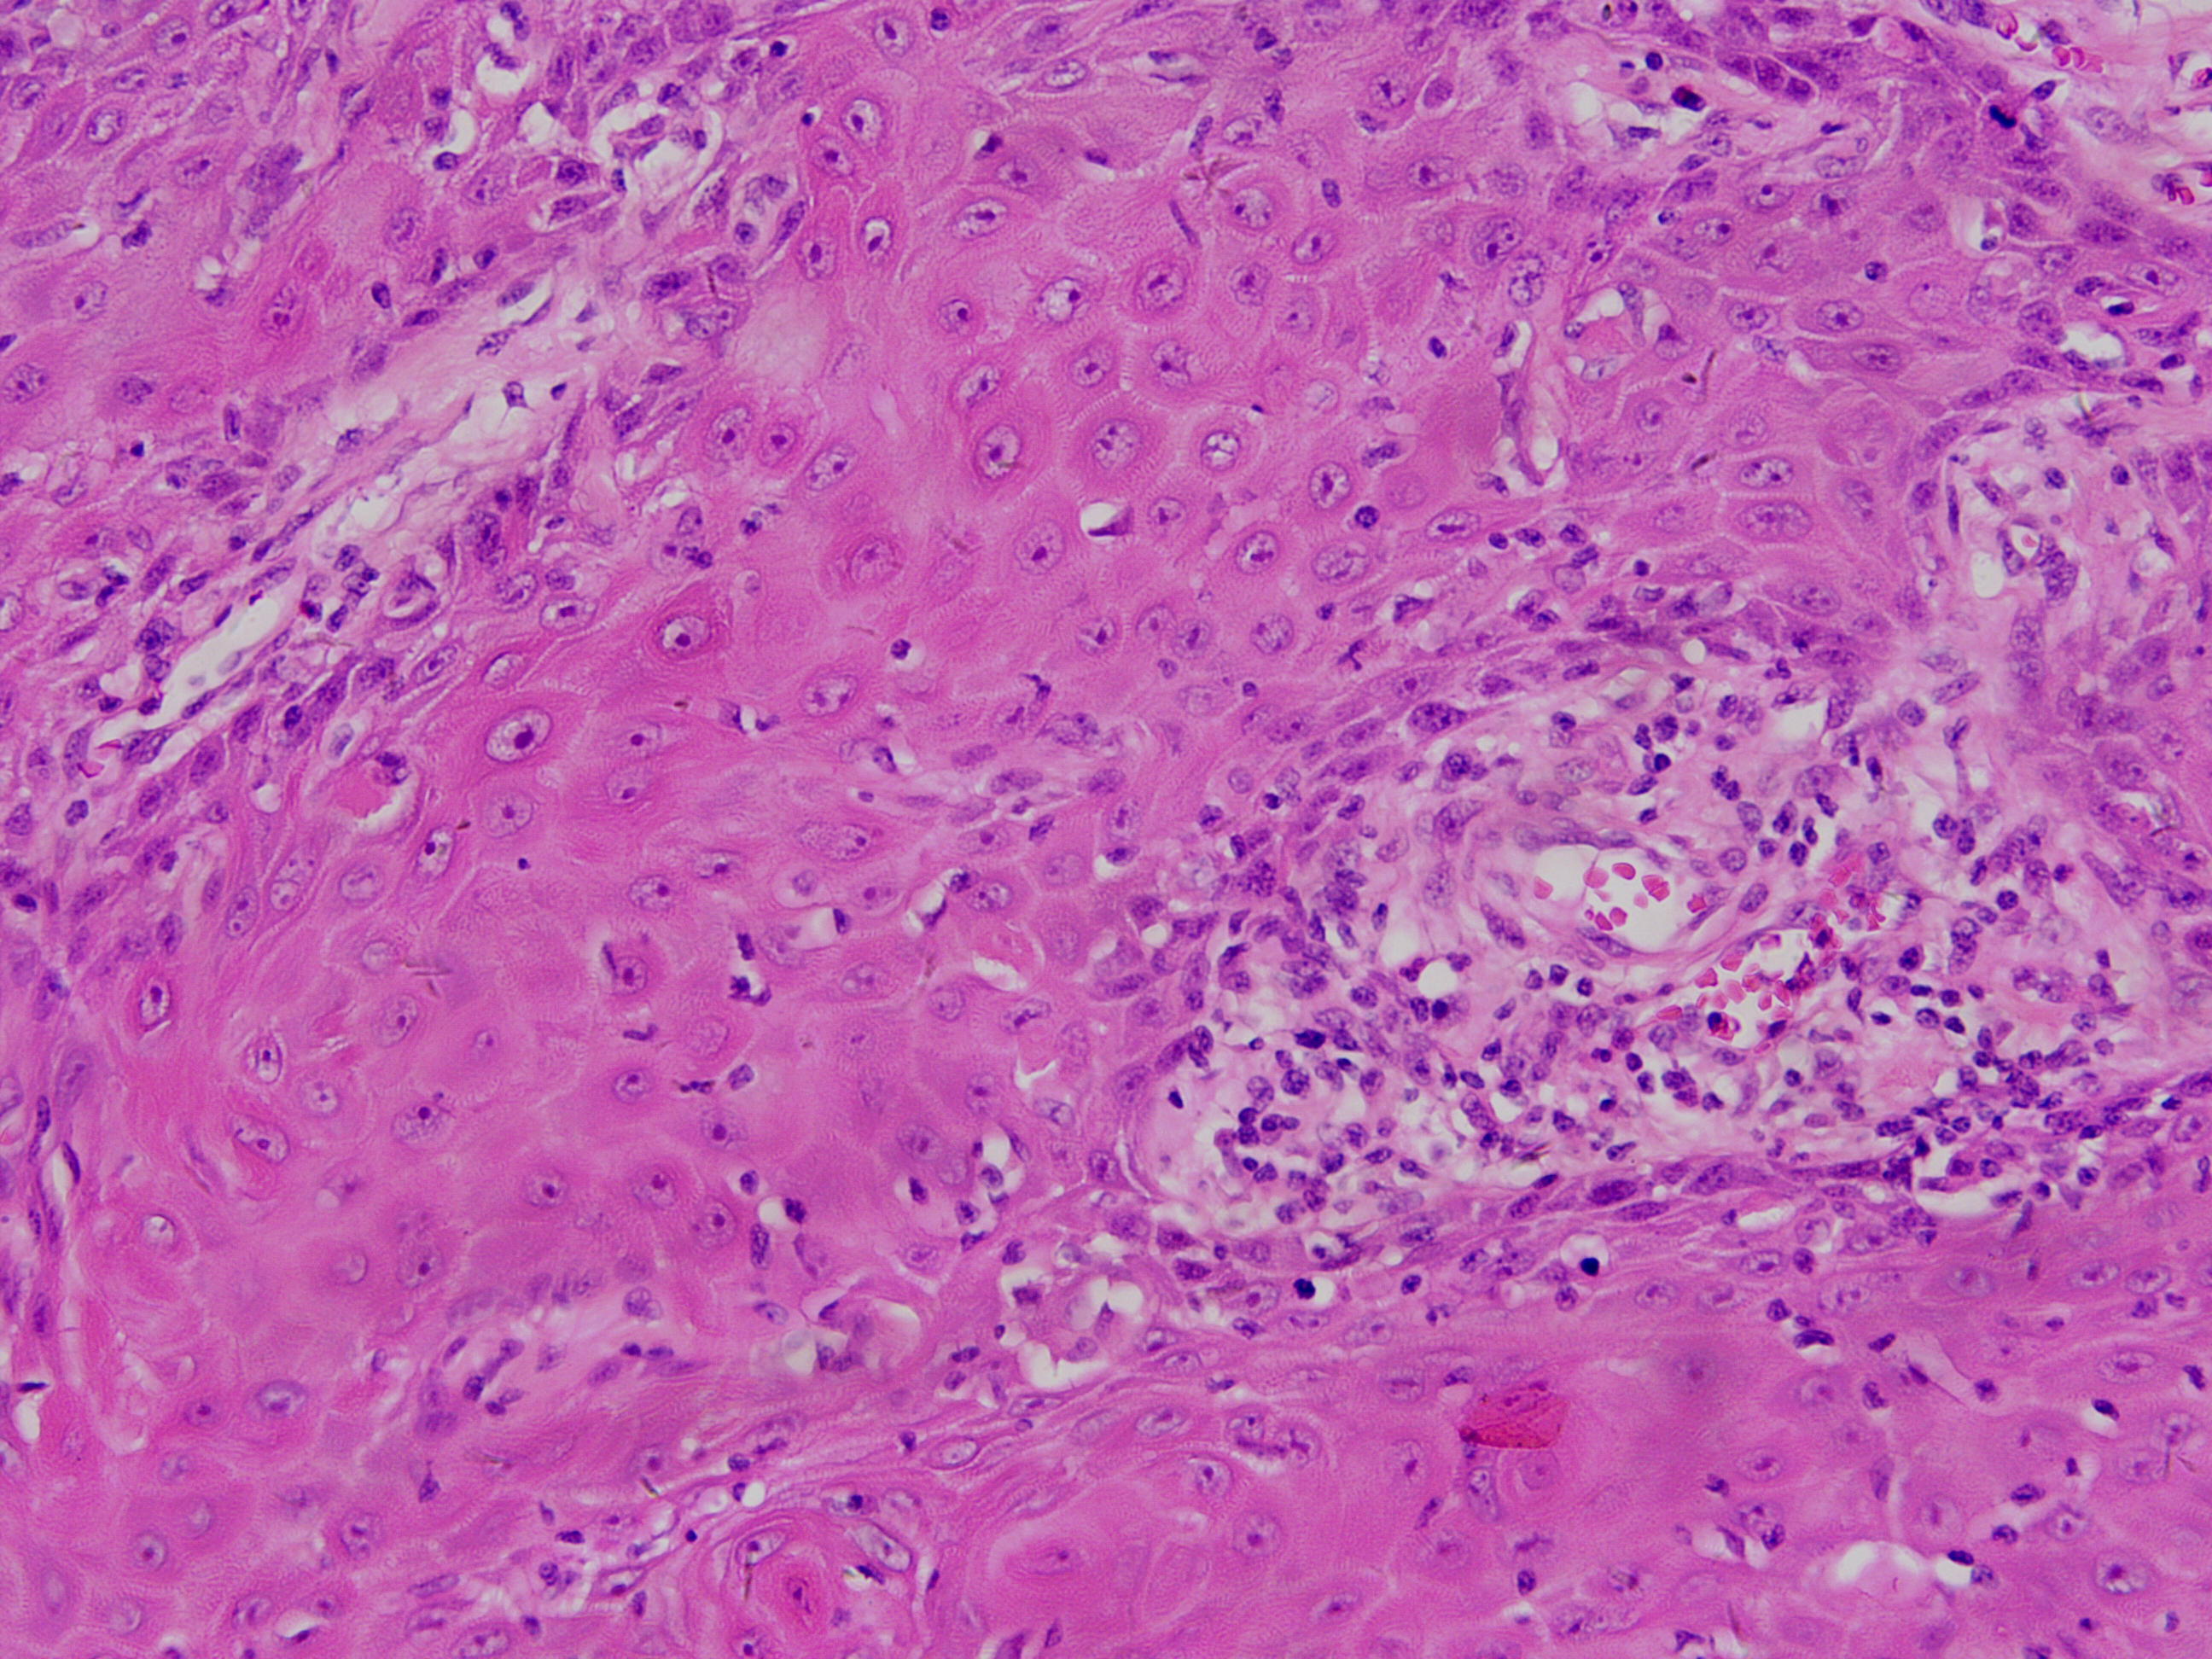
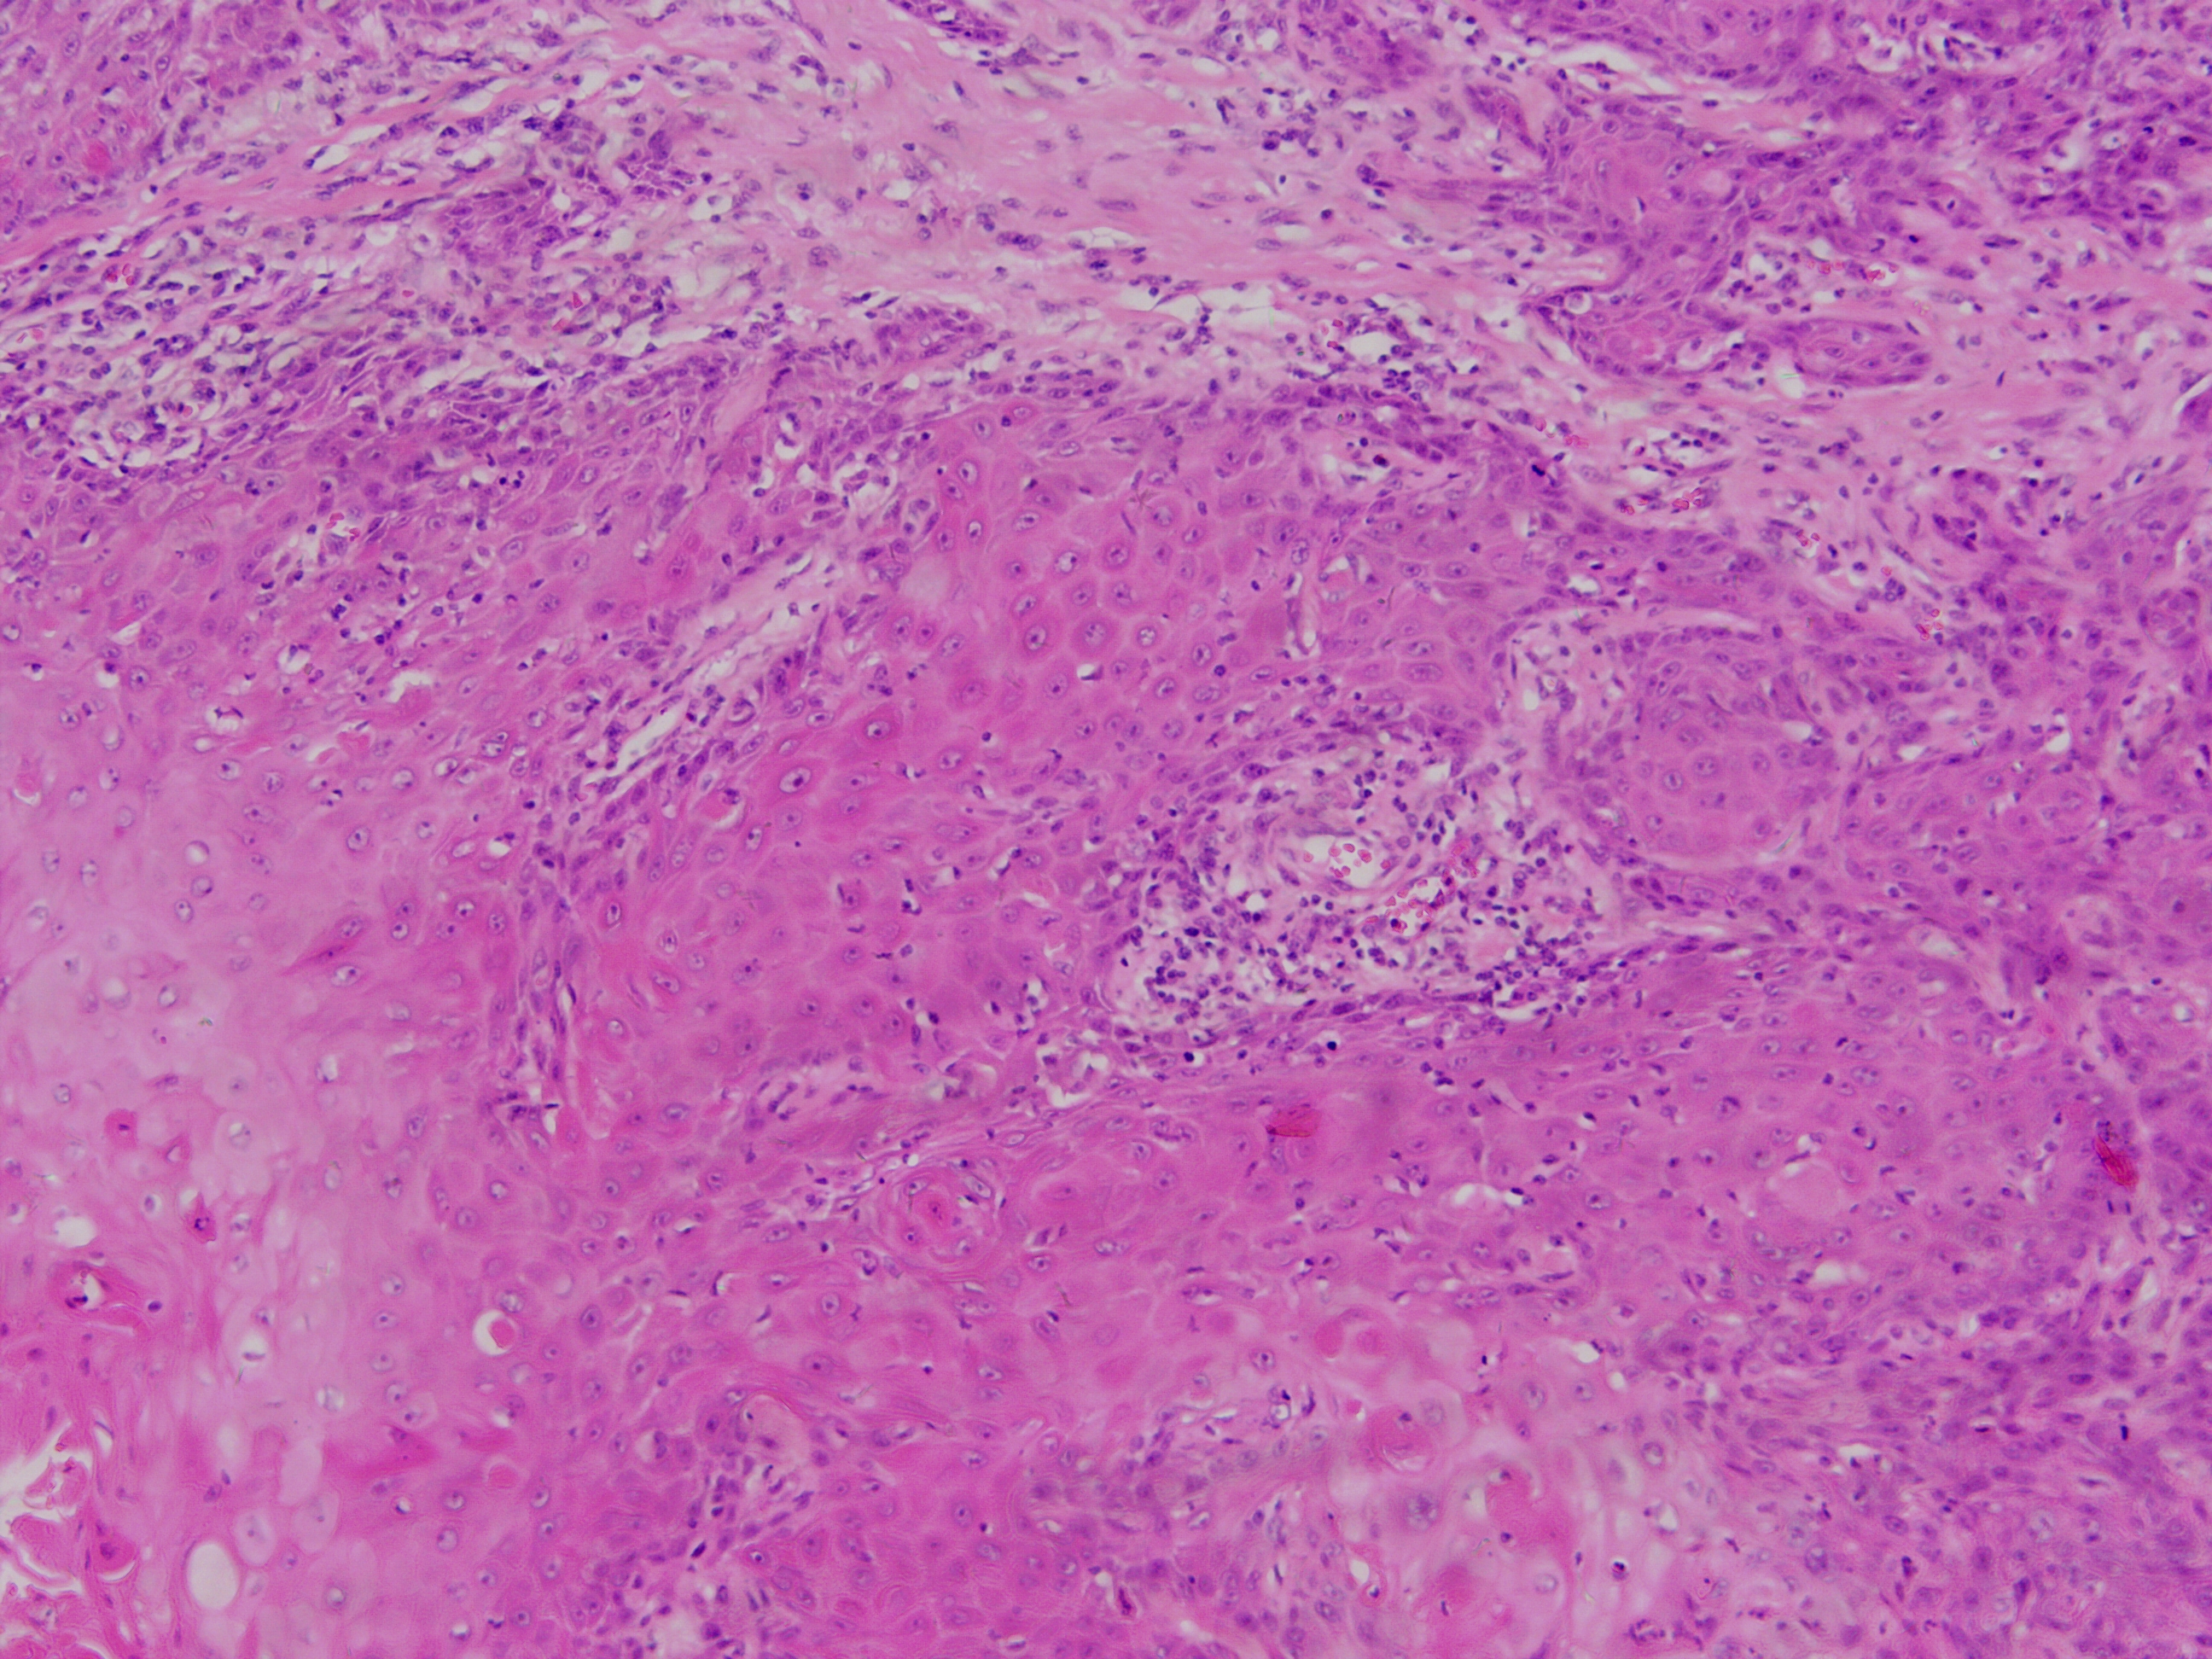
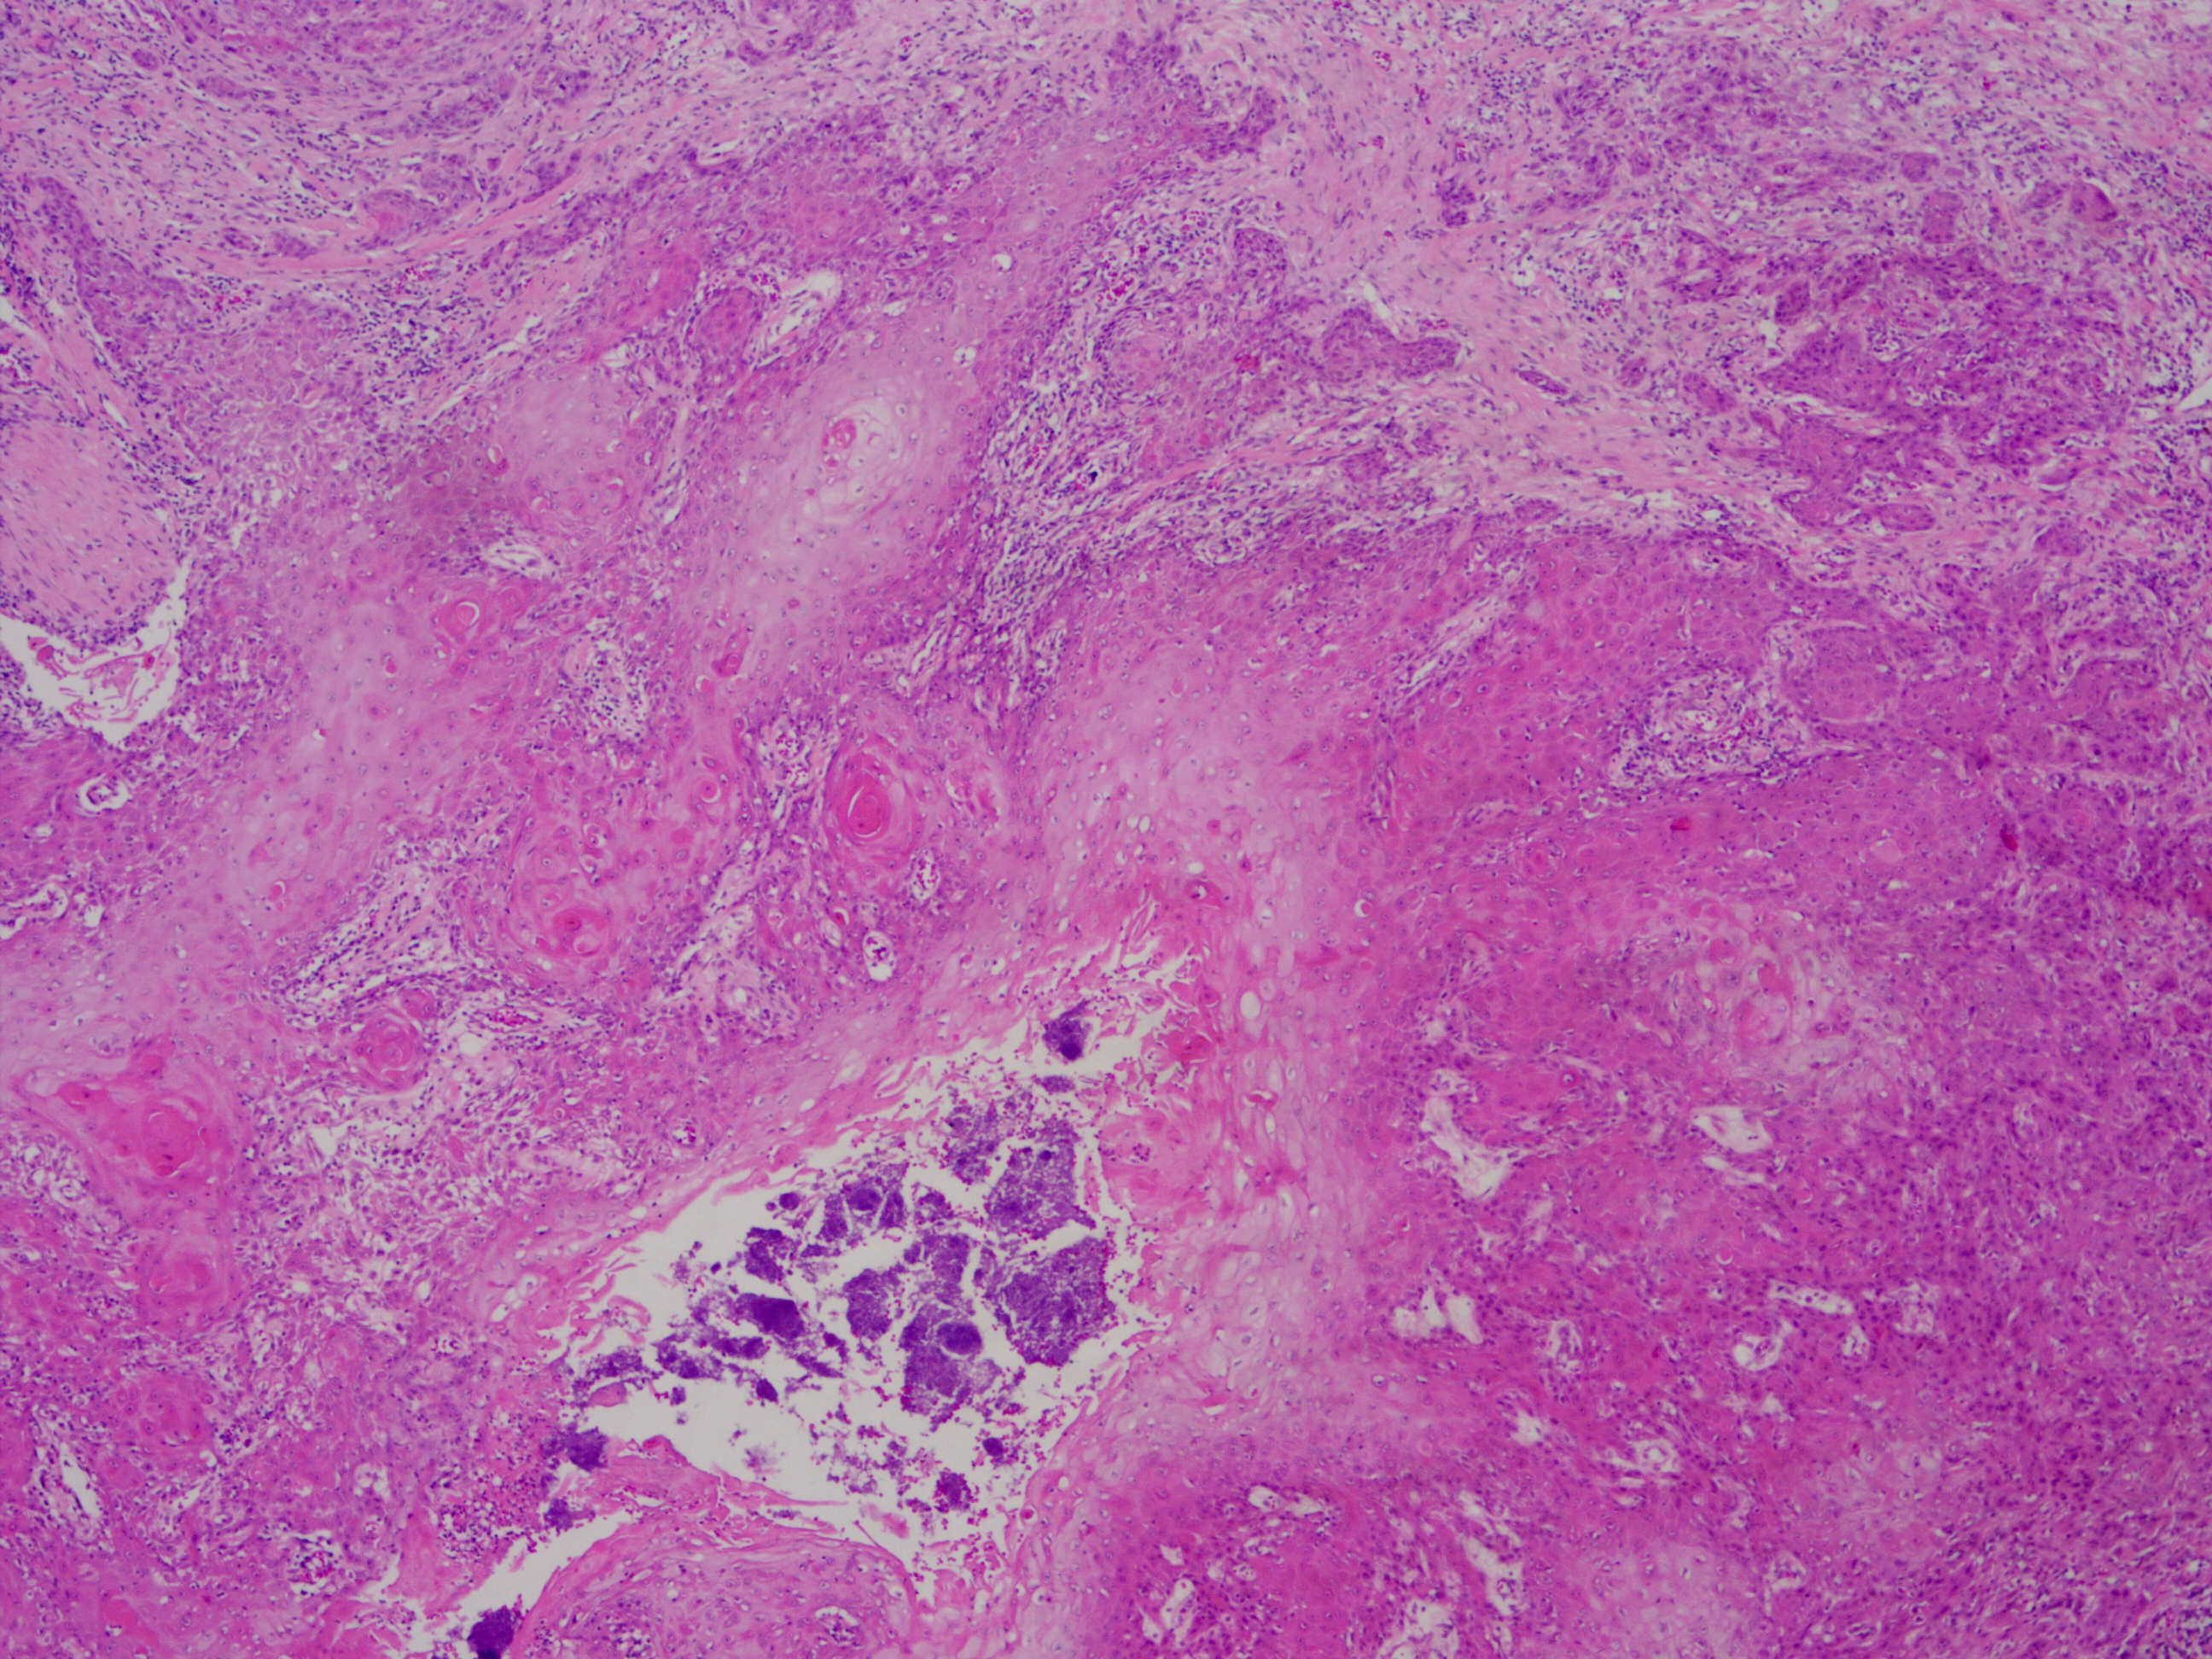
Formalin-fixed, paraffin-embedded tissue from the oral cavity or oropharynx, stained with H&E; three microscope photos from the center of the lesion at ×200, ×100 and ×40, in that order.
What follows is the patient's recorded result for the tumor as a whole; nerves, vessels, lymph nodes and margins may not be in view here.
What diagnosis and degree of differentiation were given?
Moderately differentiated squamous cell carcinoma of the oral cavity or oropharynx.
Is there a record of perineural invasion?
No, none was recorded.
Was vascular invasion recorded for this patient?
No, none was recorded.
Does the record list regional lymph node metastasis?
No, none was recorded.
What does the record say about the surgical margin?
Clear of tumor.